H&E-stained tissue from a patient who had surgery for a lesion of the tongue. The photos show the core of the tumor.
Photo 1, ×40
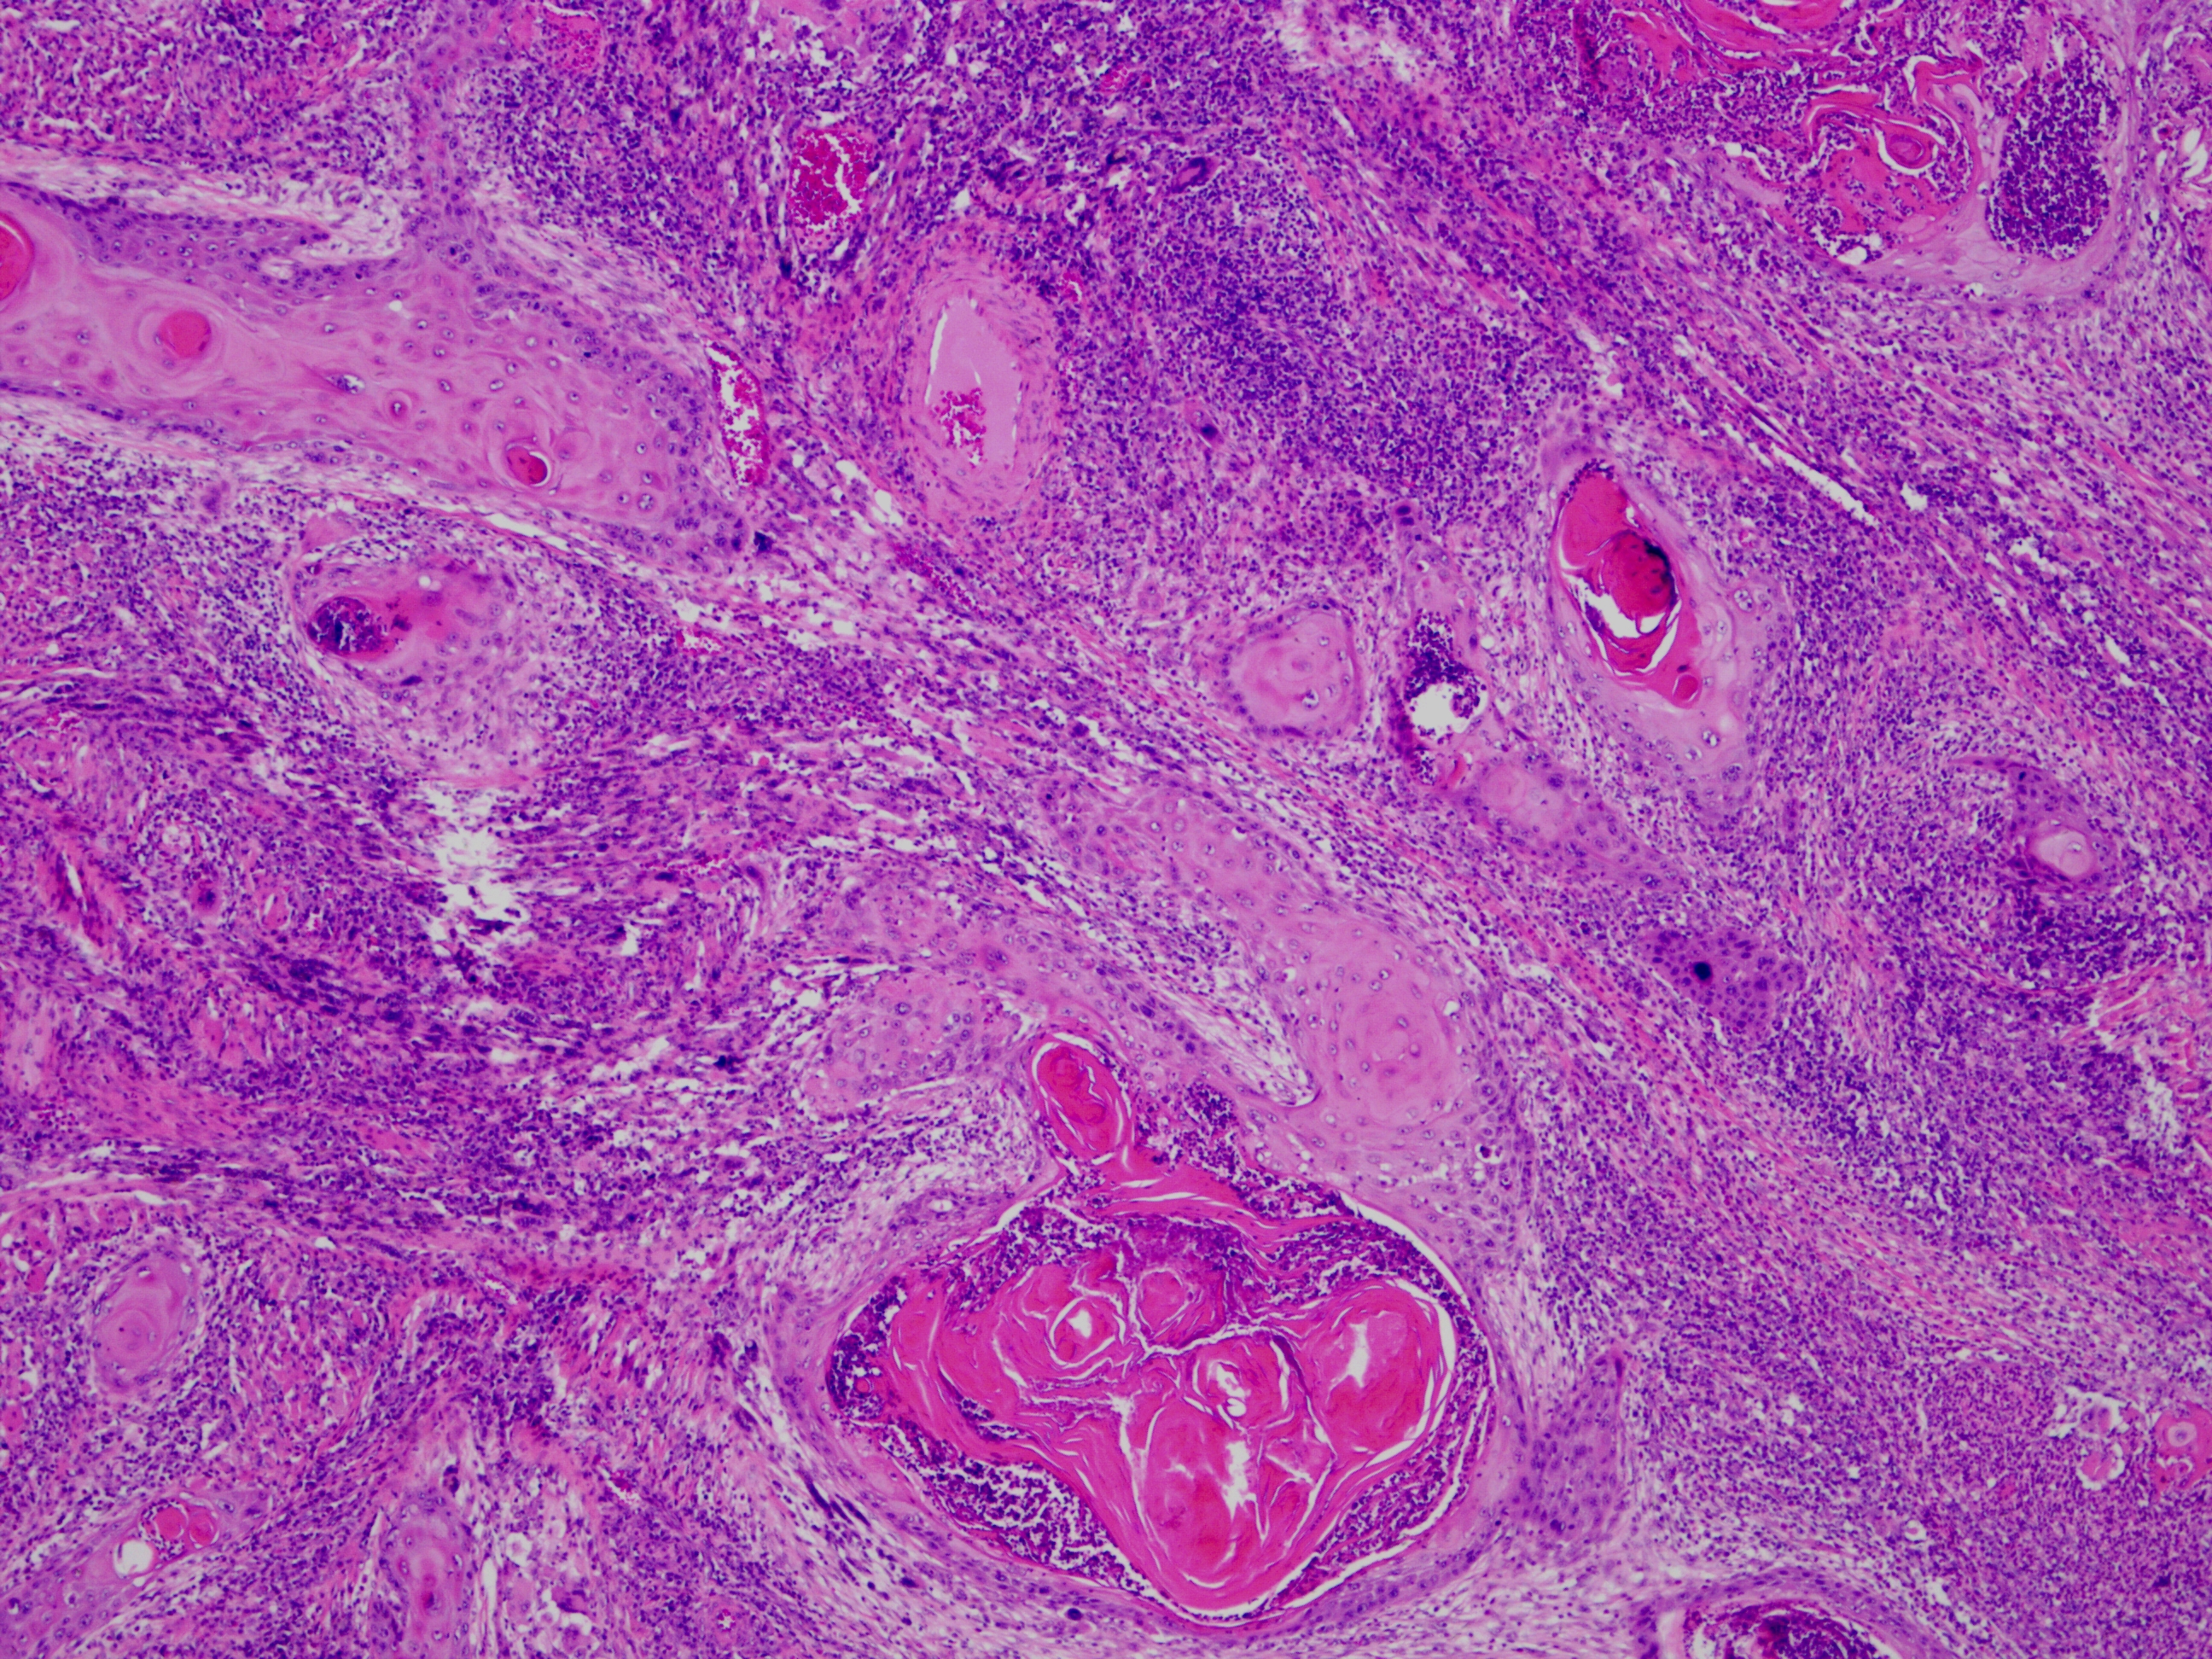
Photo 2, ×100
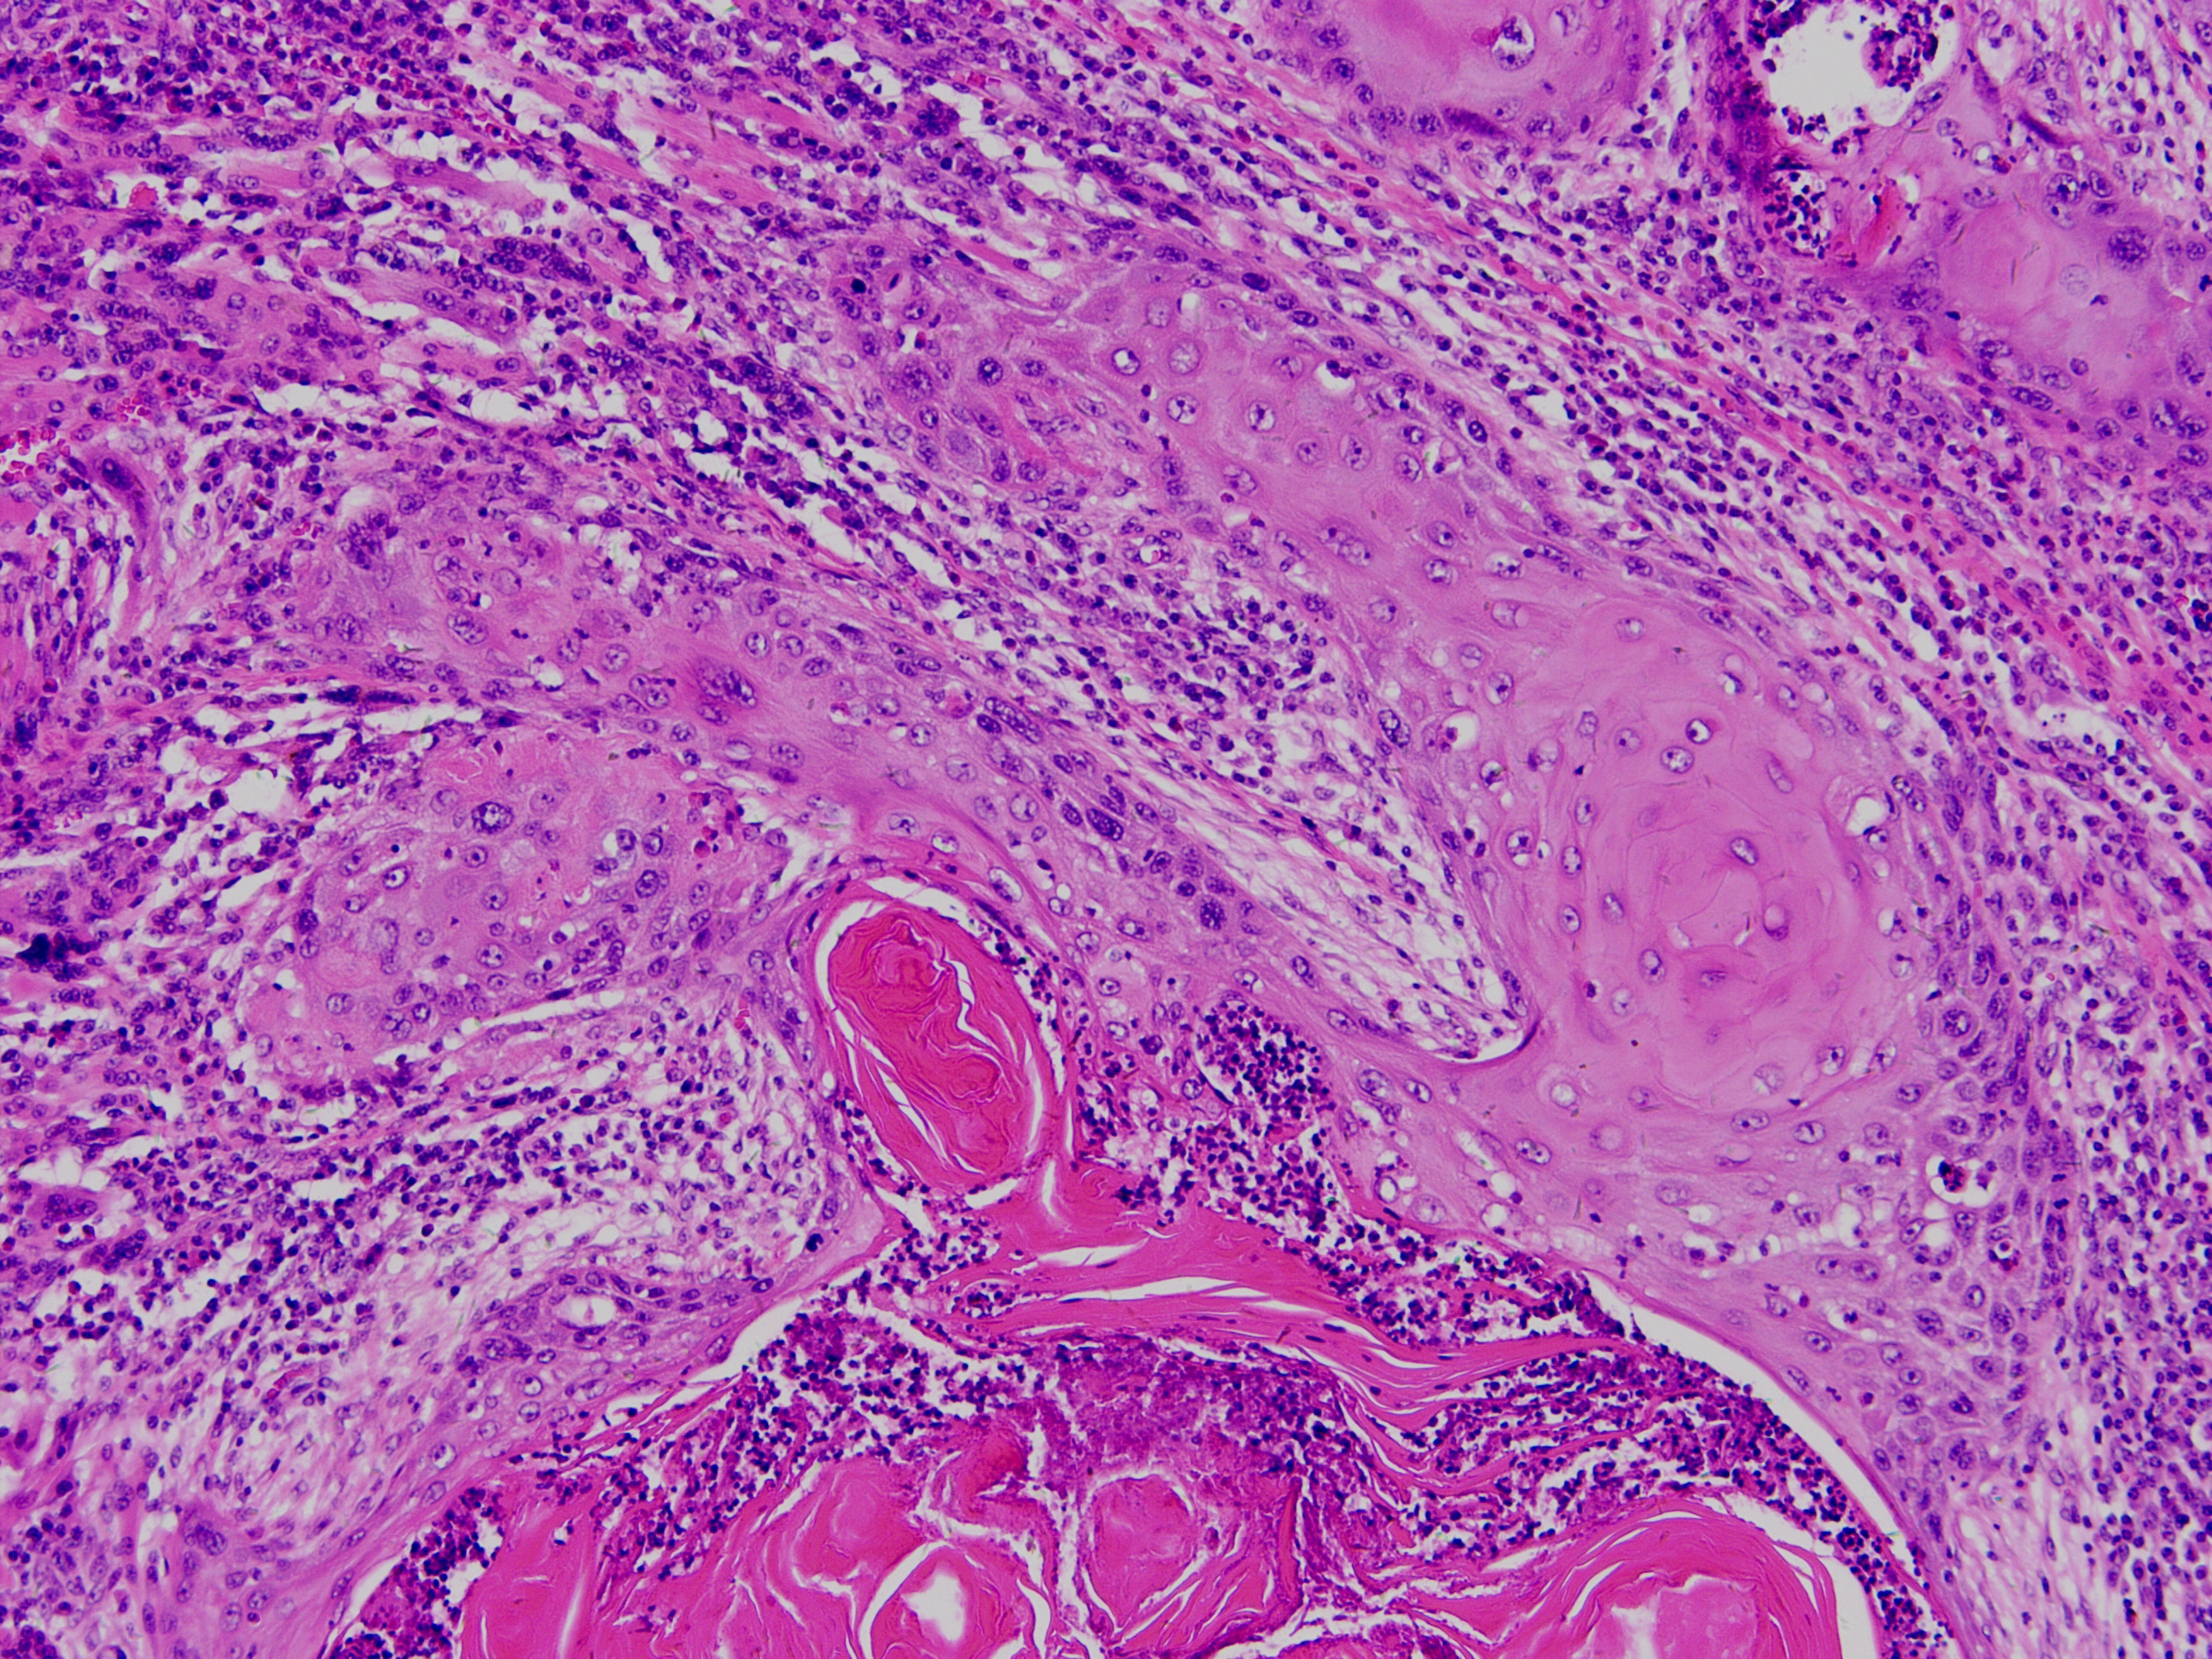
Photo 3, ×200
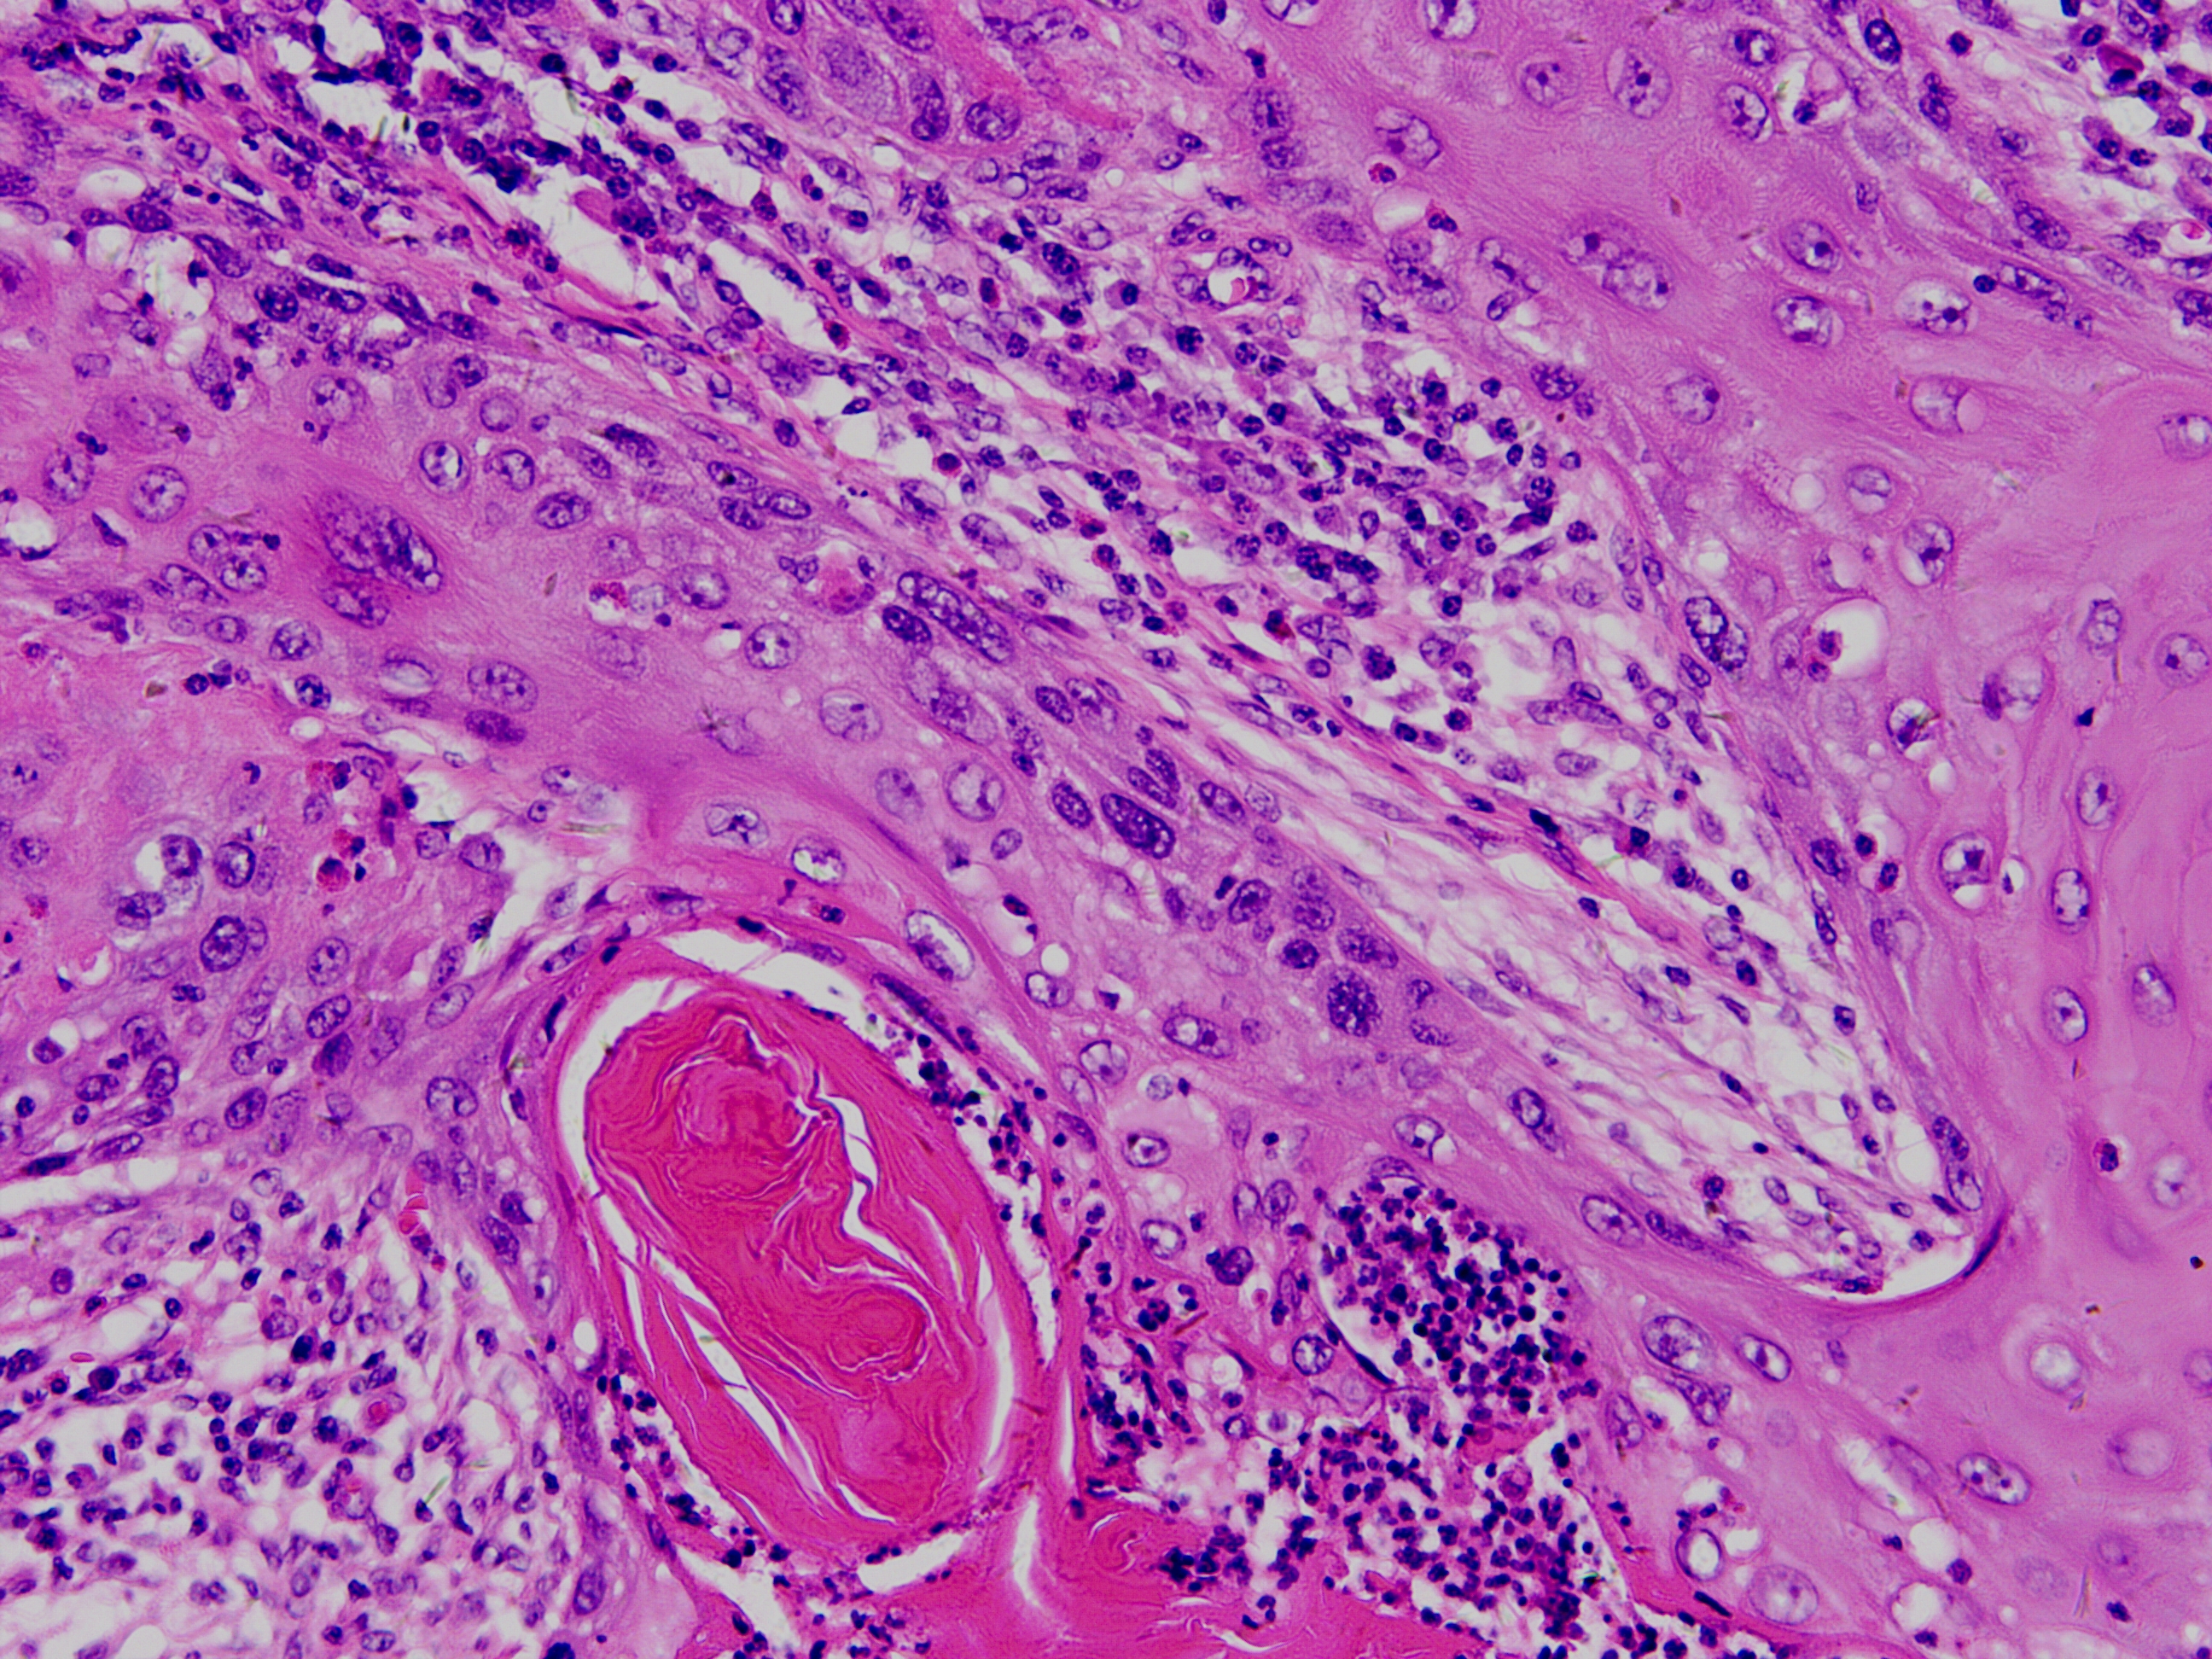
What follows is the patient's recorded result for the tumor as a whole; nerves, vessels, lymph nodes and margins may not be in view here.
Pathology gave a diagnosis of oral squamous cell carcinoma, well differentiated. The record shows no vascular invasion, perineural invasion or lymph node metastasis. The surgical margin was recorded as clear of tumor.